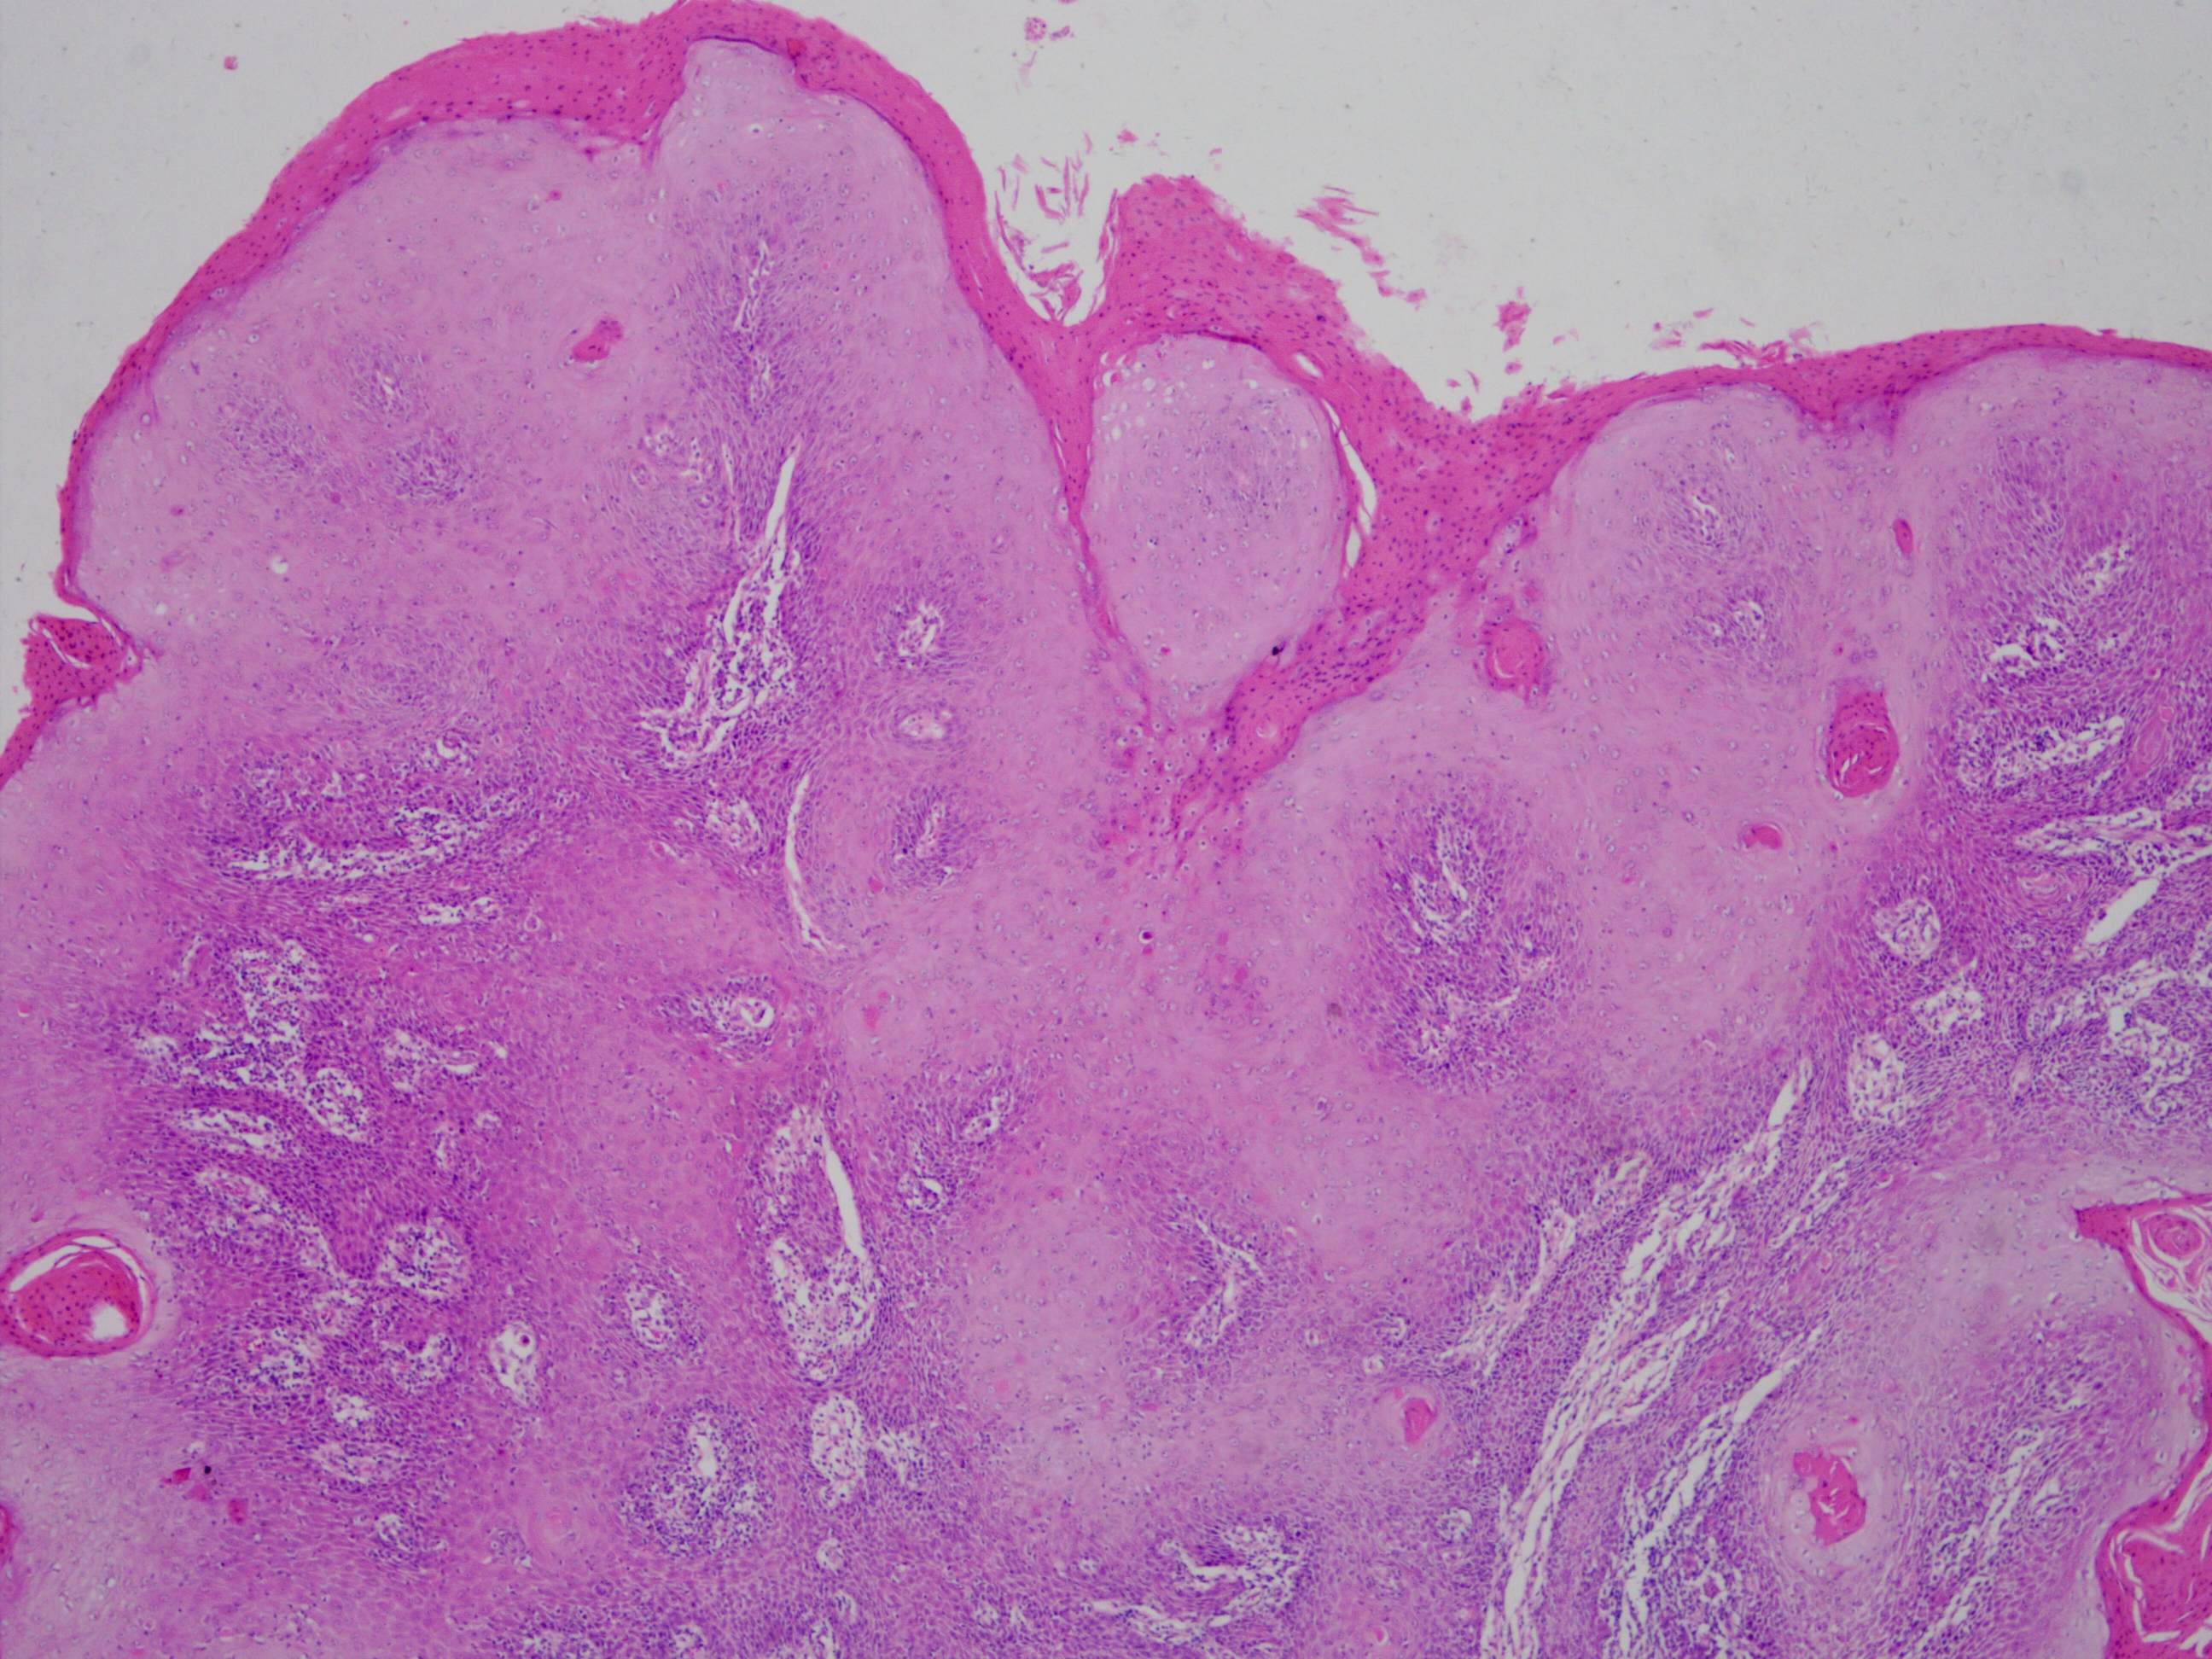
Figure 1. H&E, total magnification 40×.
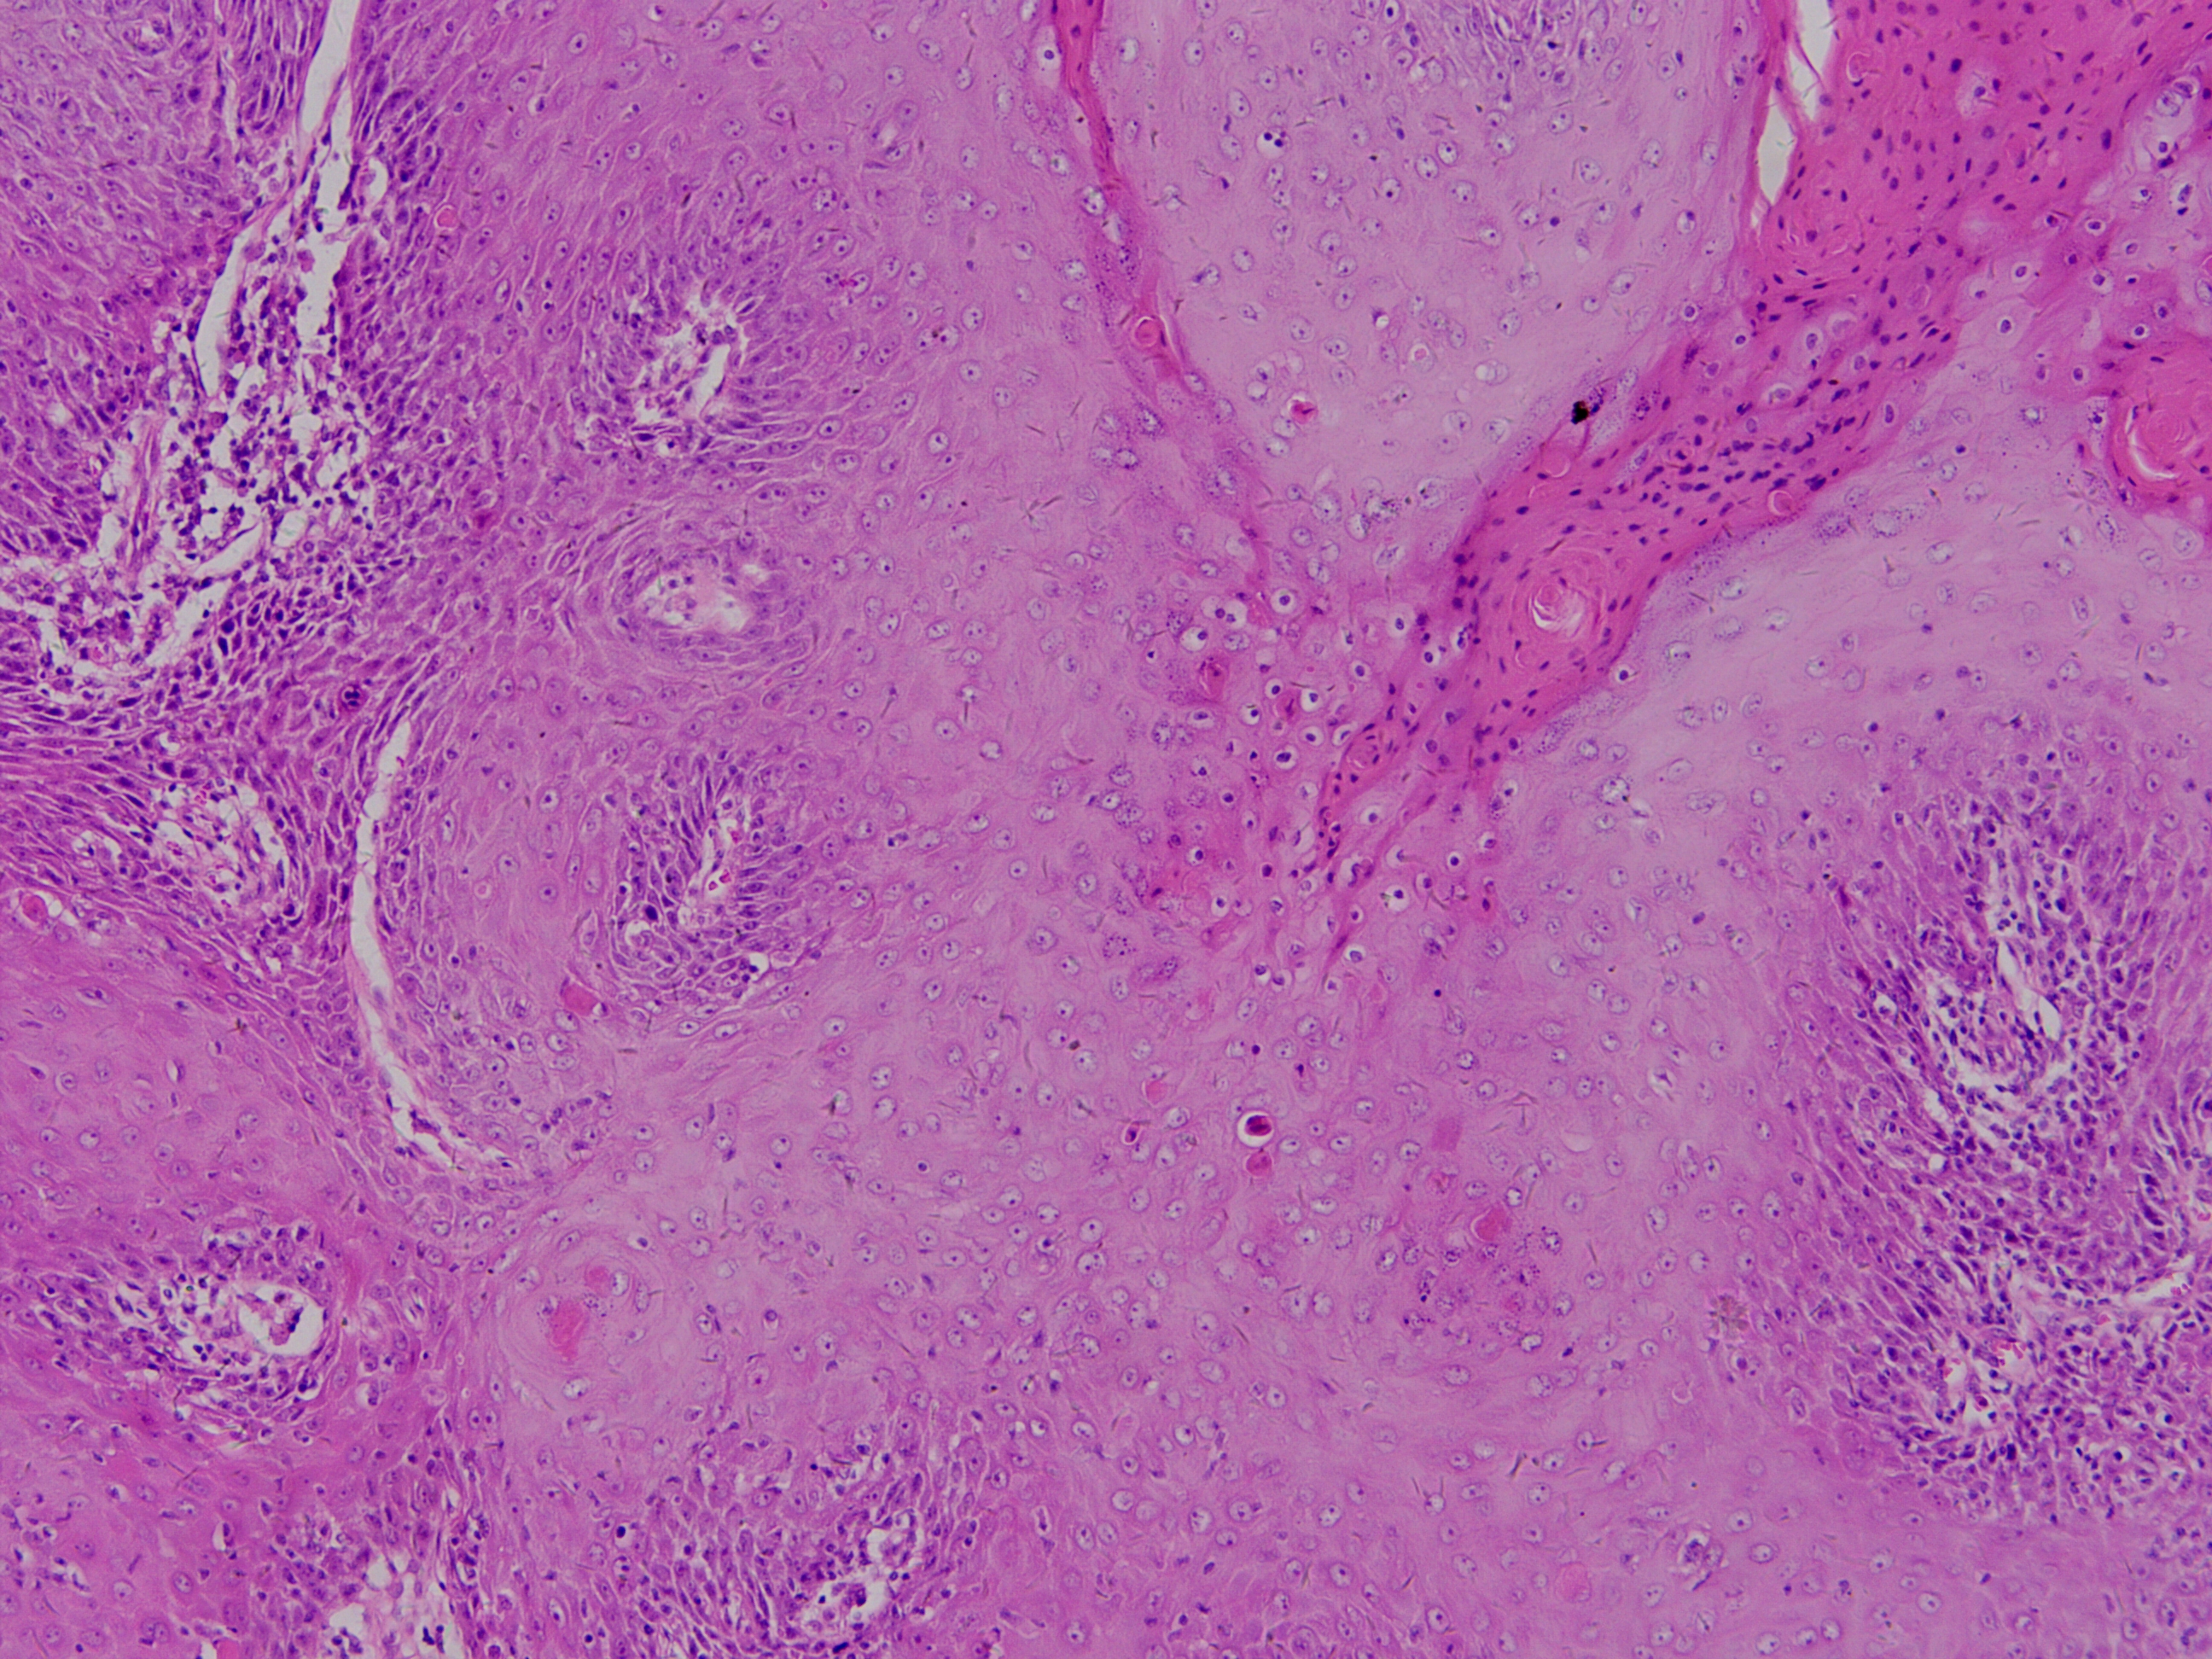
Figure 2. H&E, total magnification 100×.
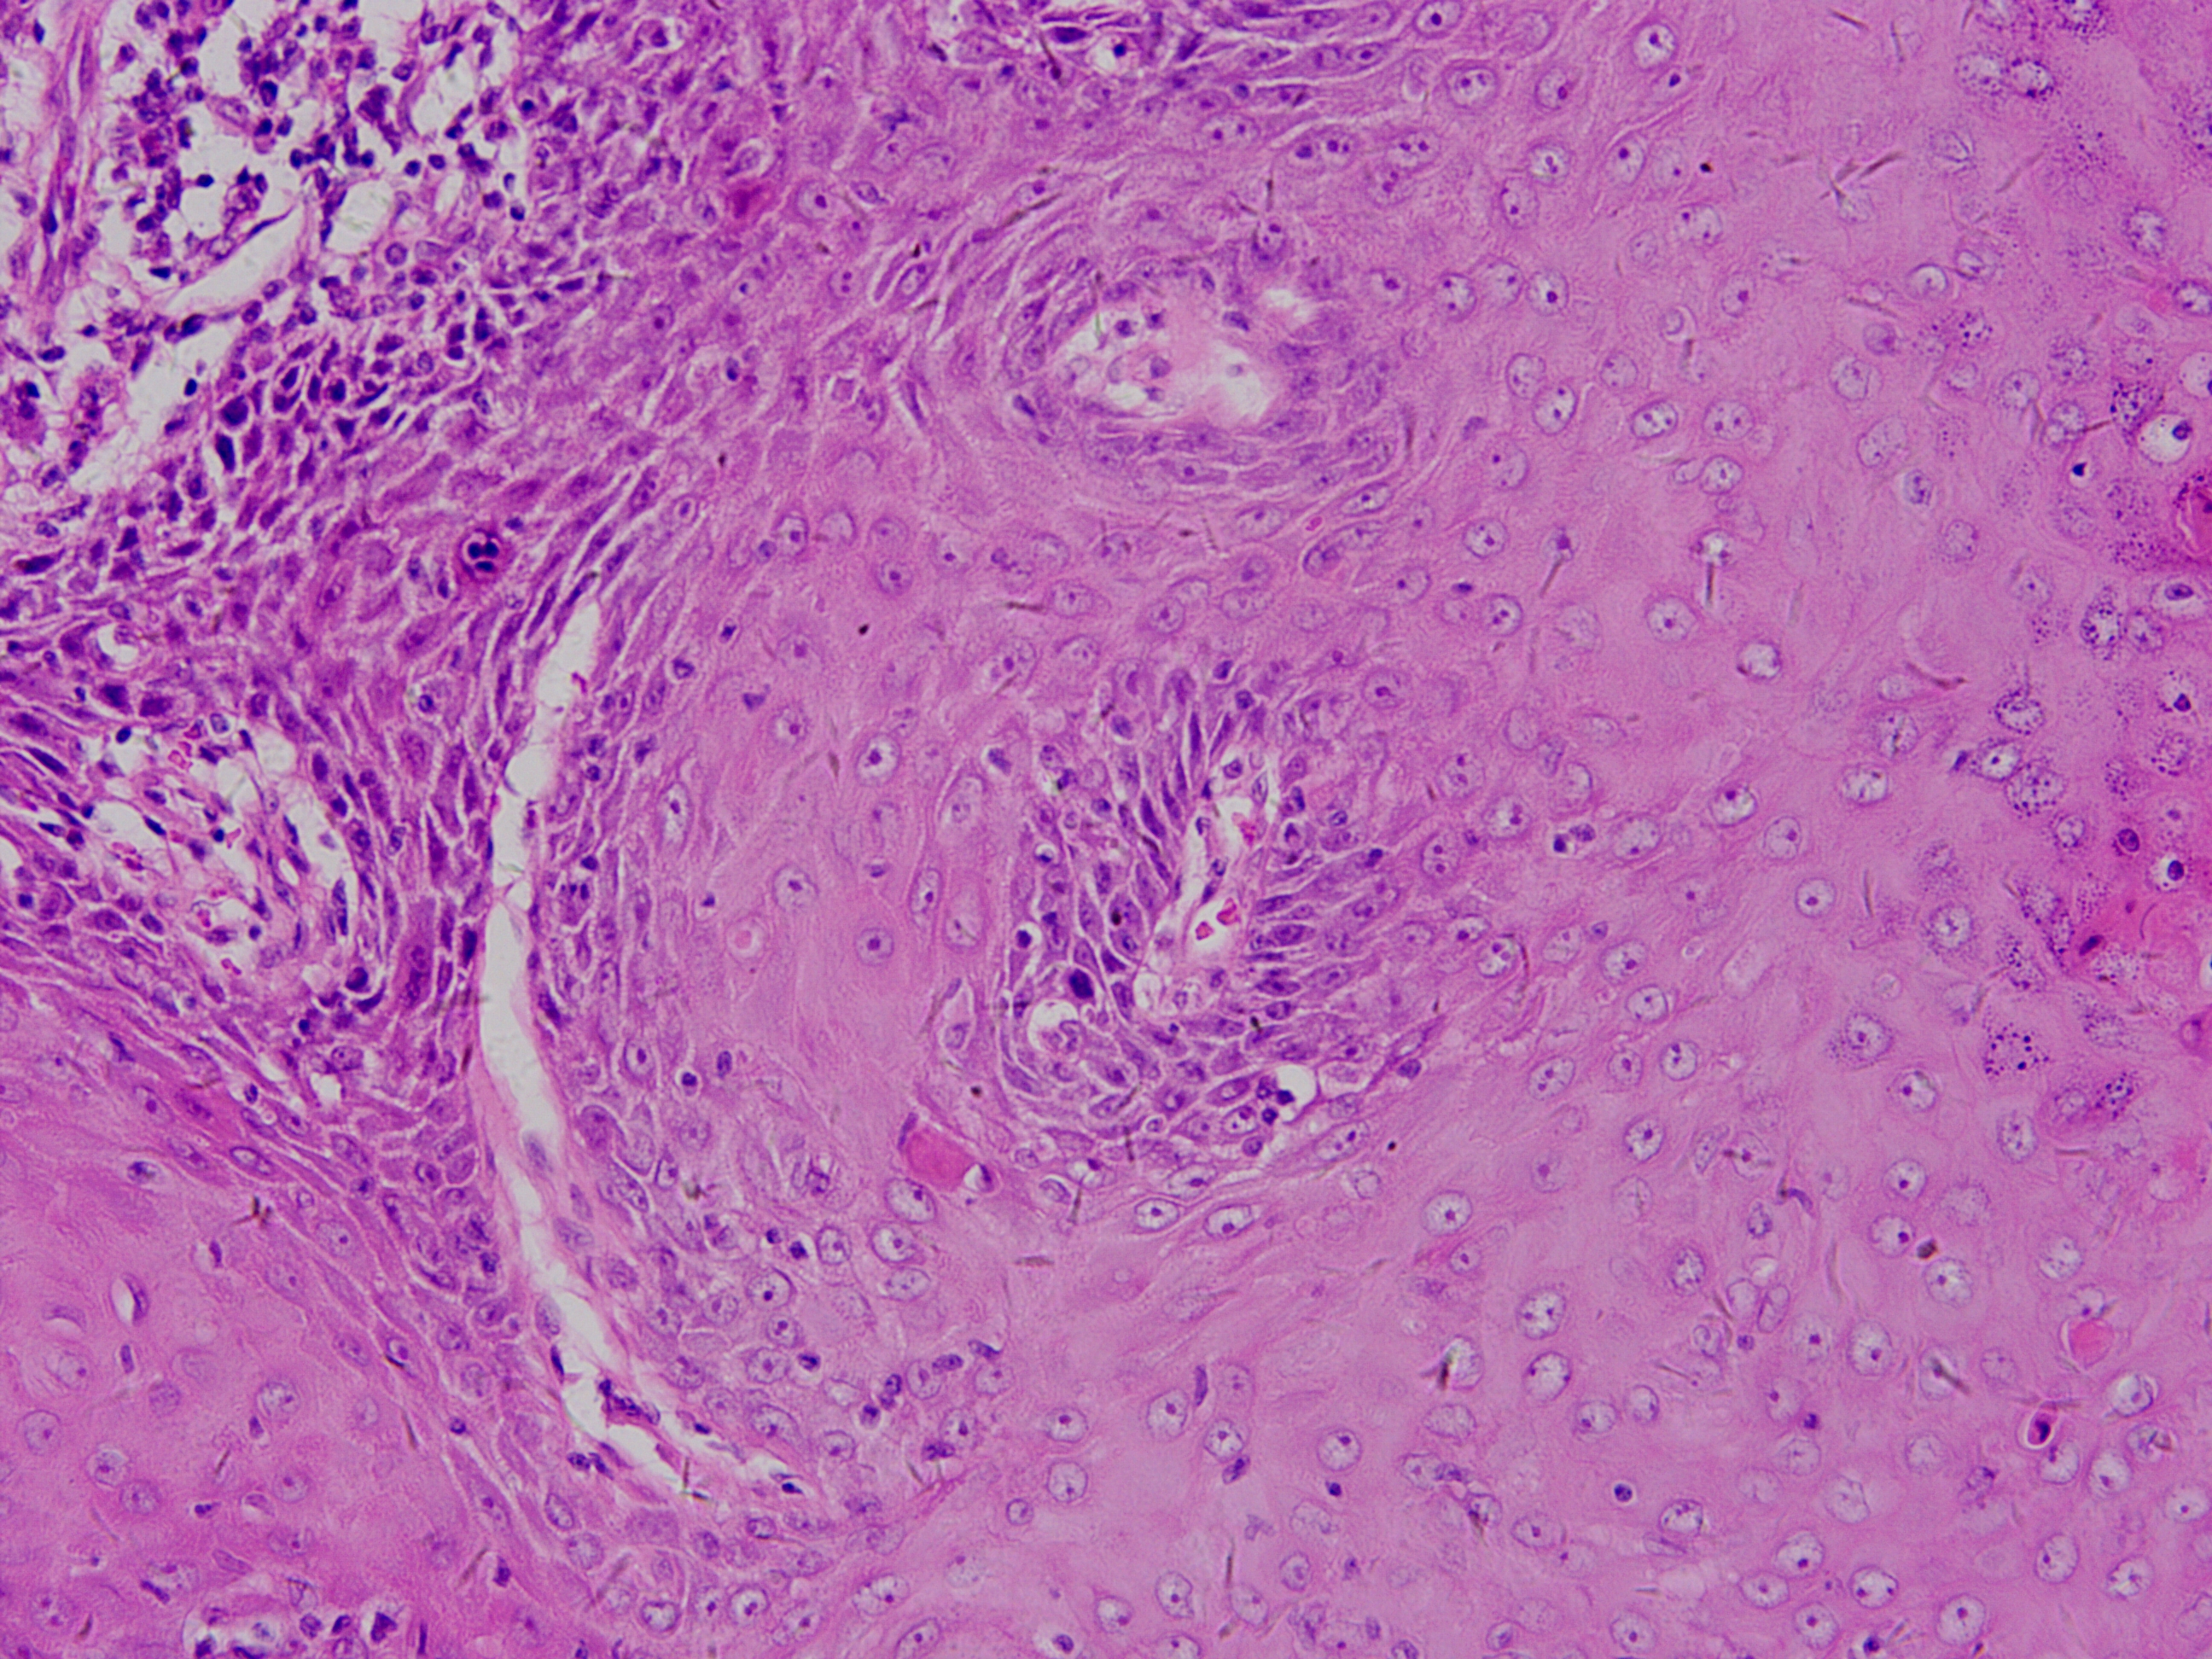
Figure 3. H&E, total magnification 200×.
H&E section from the gingiva or jaw showing the central part of the tumor.
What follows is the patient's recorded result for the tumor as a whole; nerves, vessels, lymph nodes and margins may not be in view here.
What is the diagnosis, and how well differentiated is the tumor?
Squamous cell carcinoma, well differentiated.
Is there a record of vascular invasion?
No.
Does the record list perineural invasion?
No.
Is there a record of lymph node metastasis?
No.
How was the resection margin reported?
Negative.